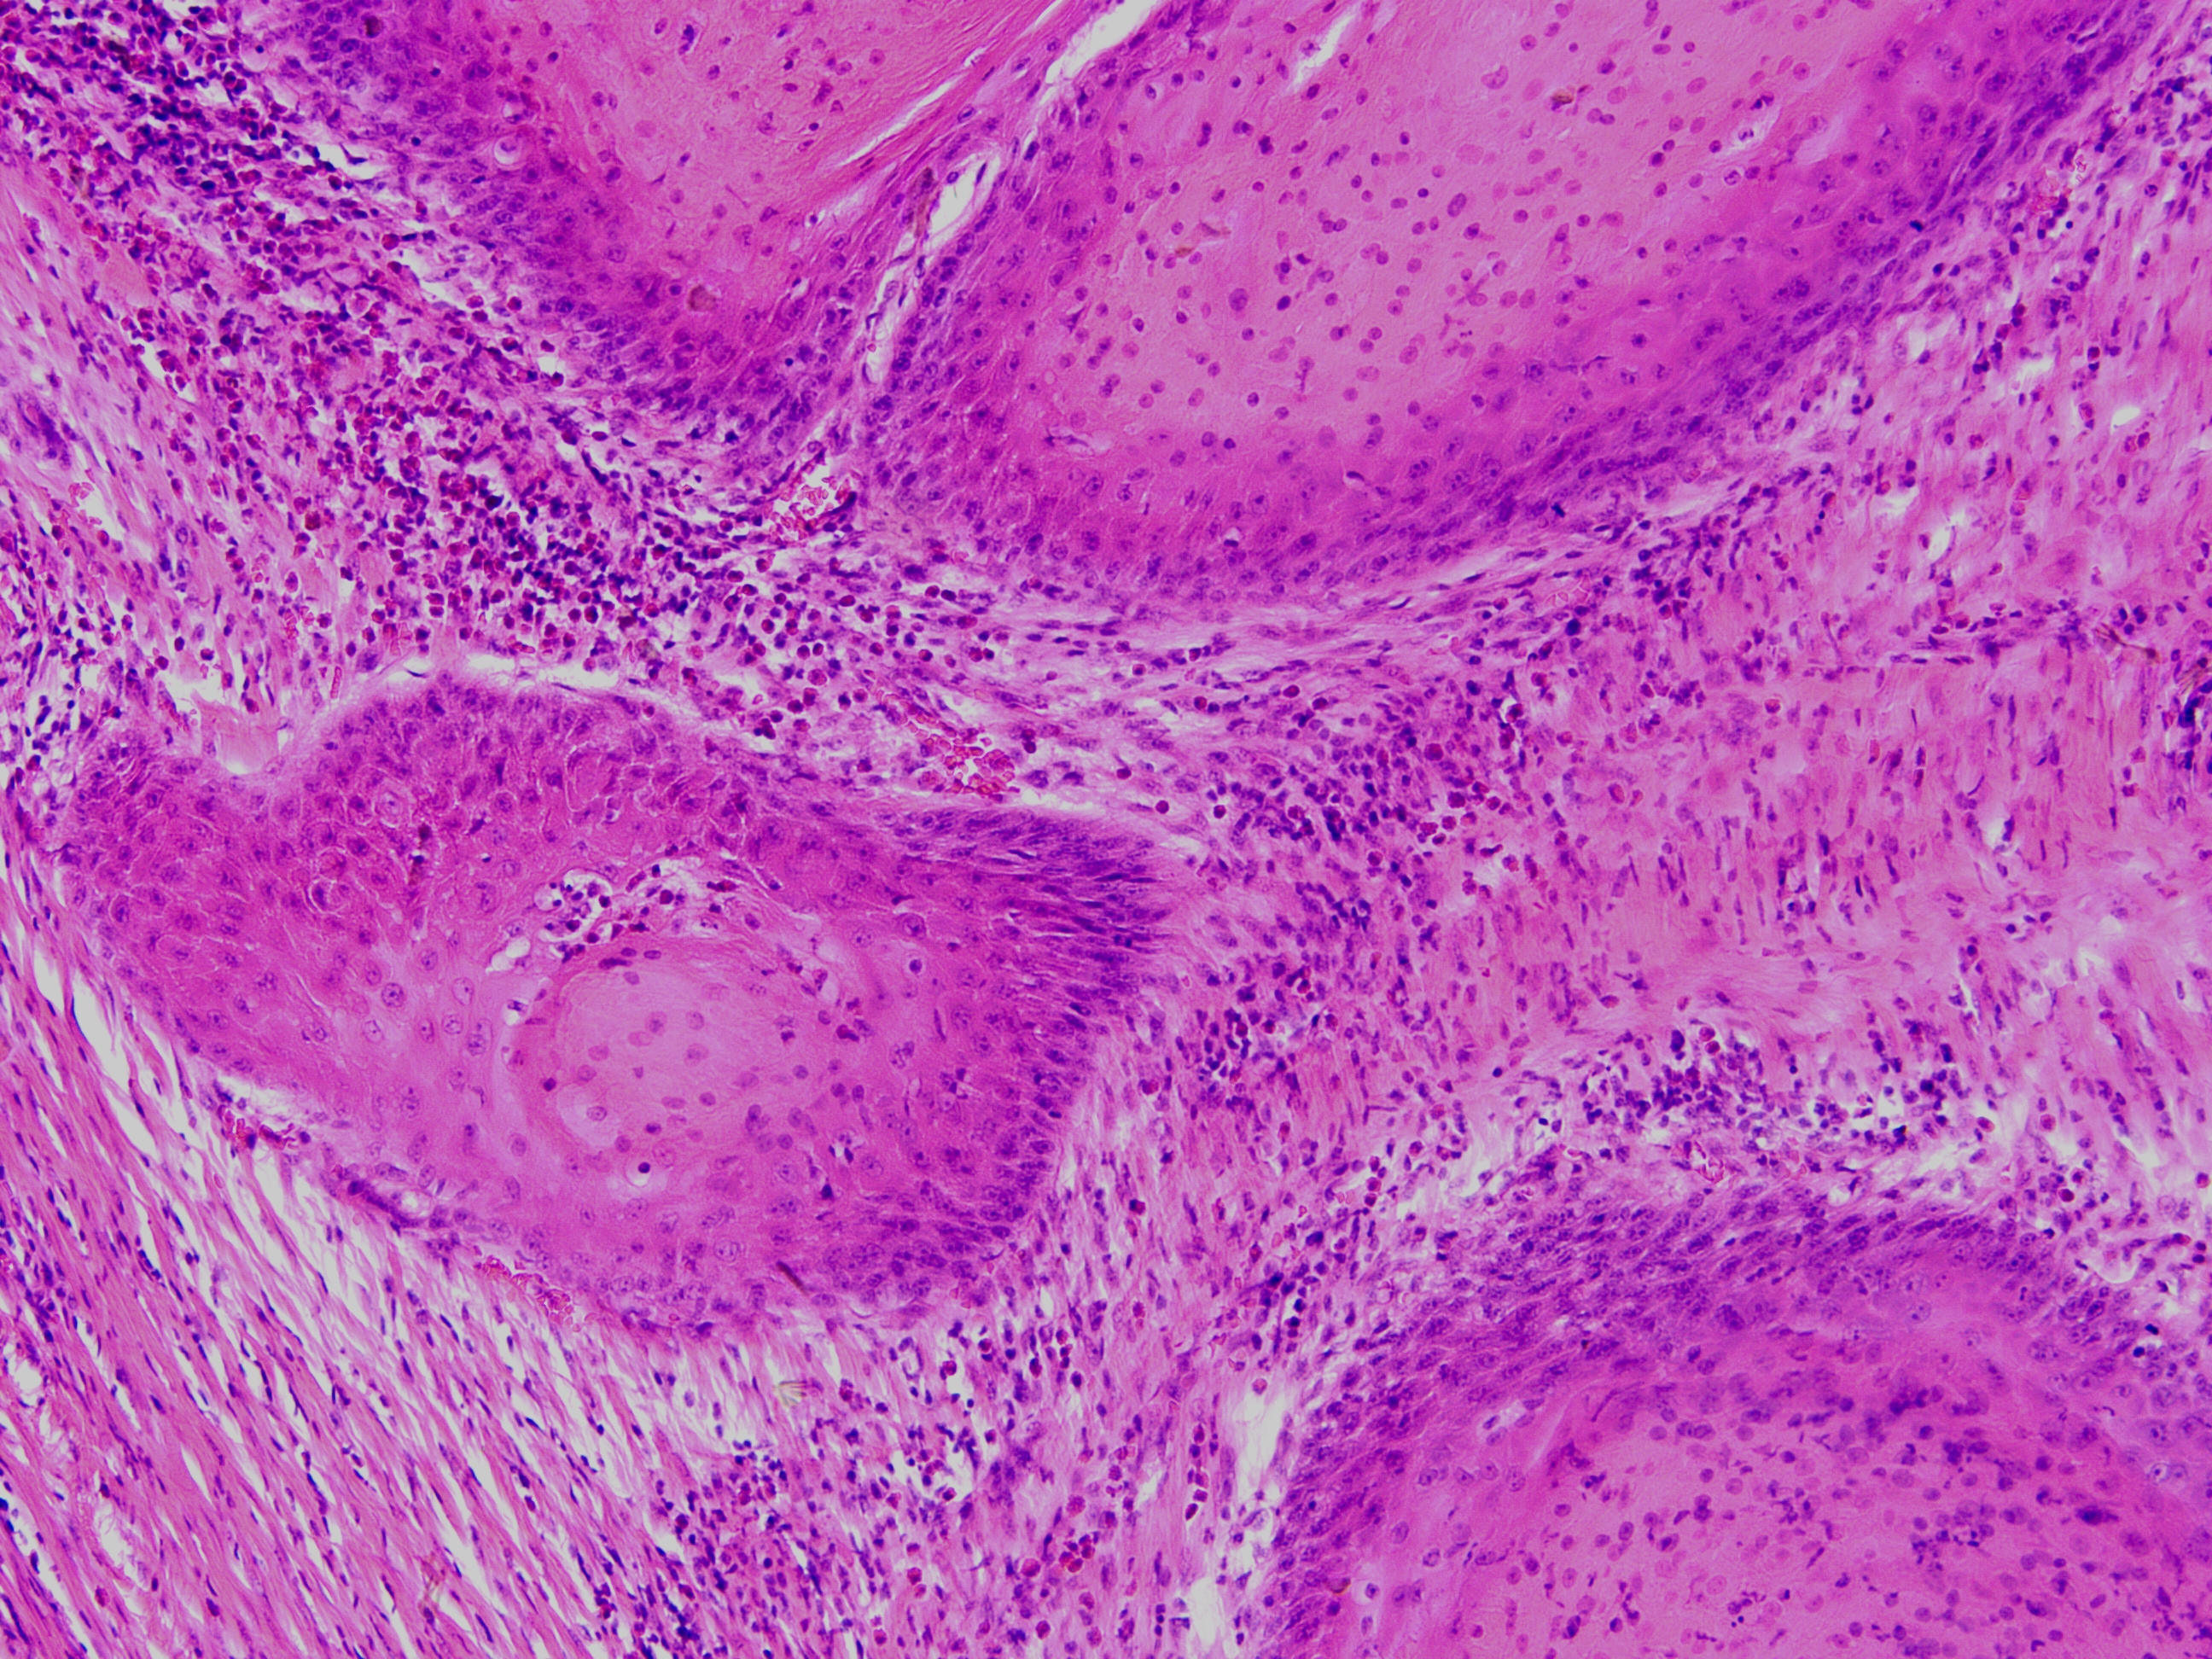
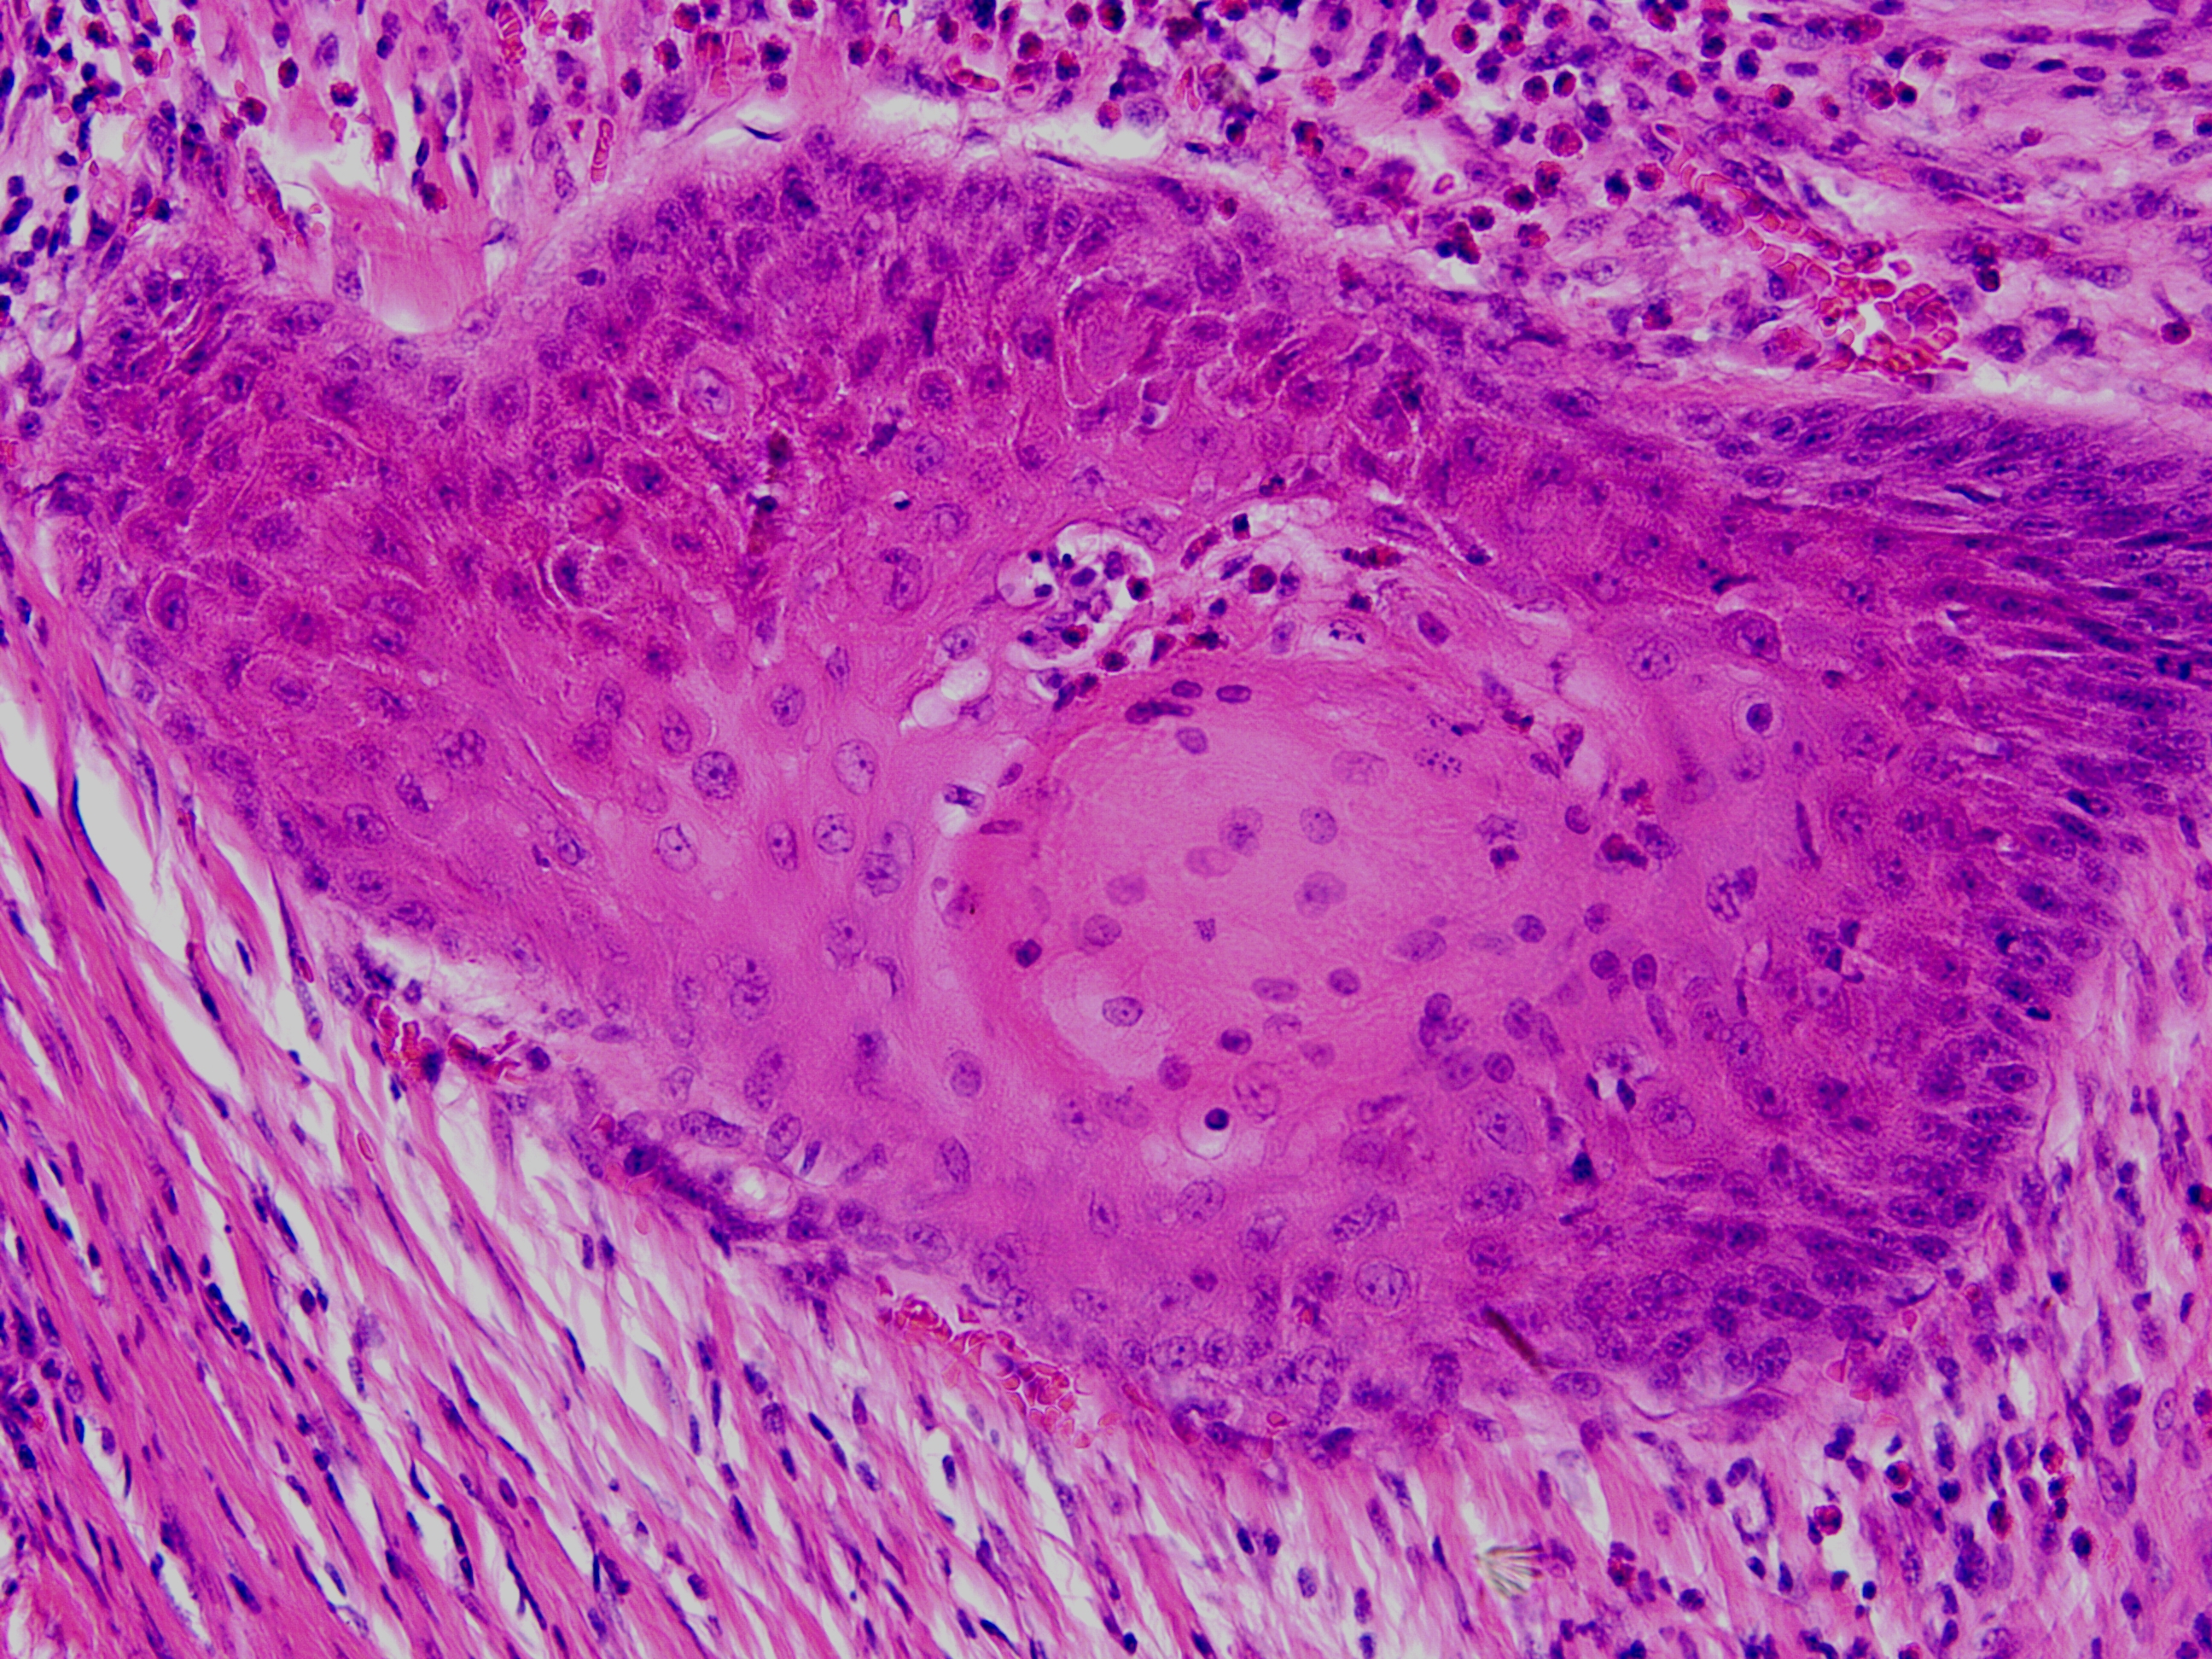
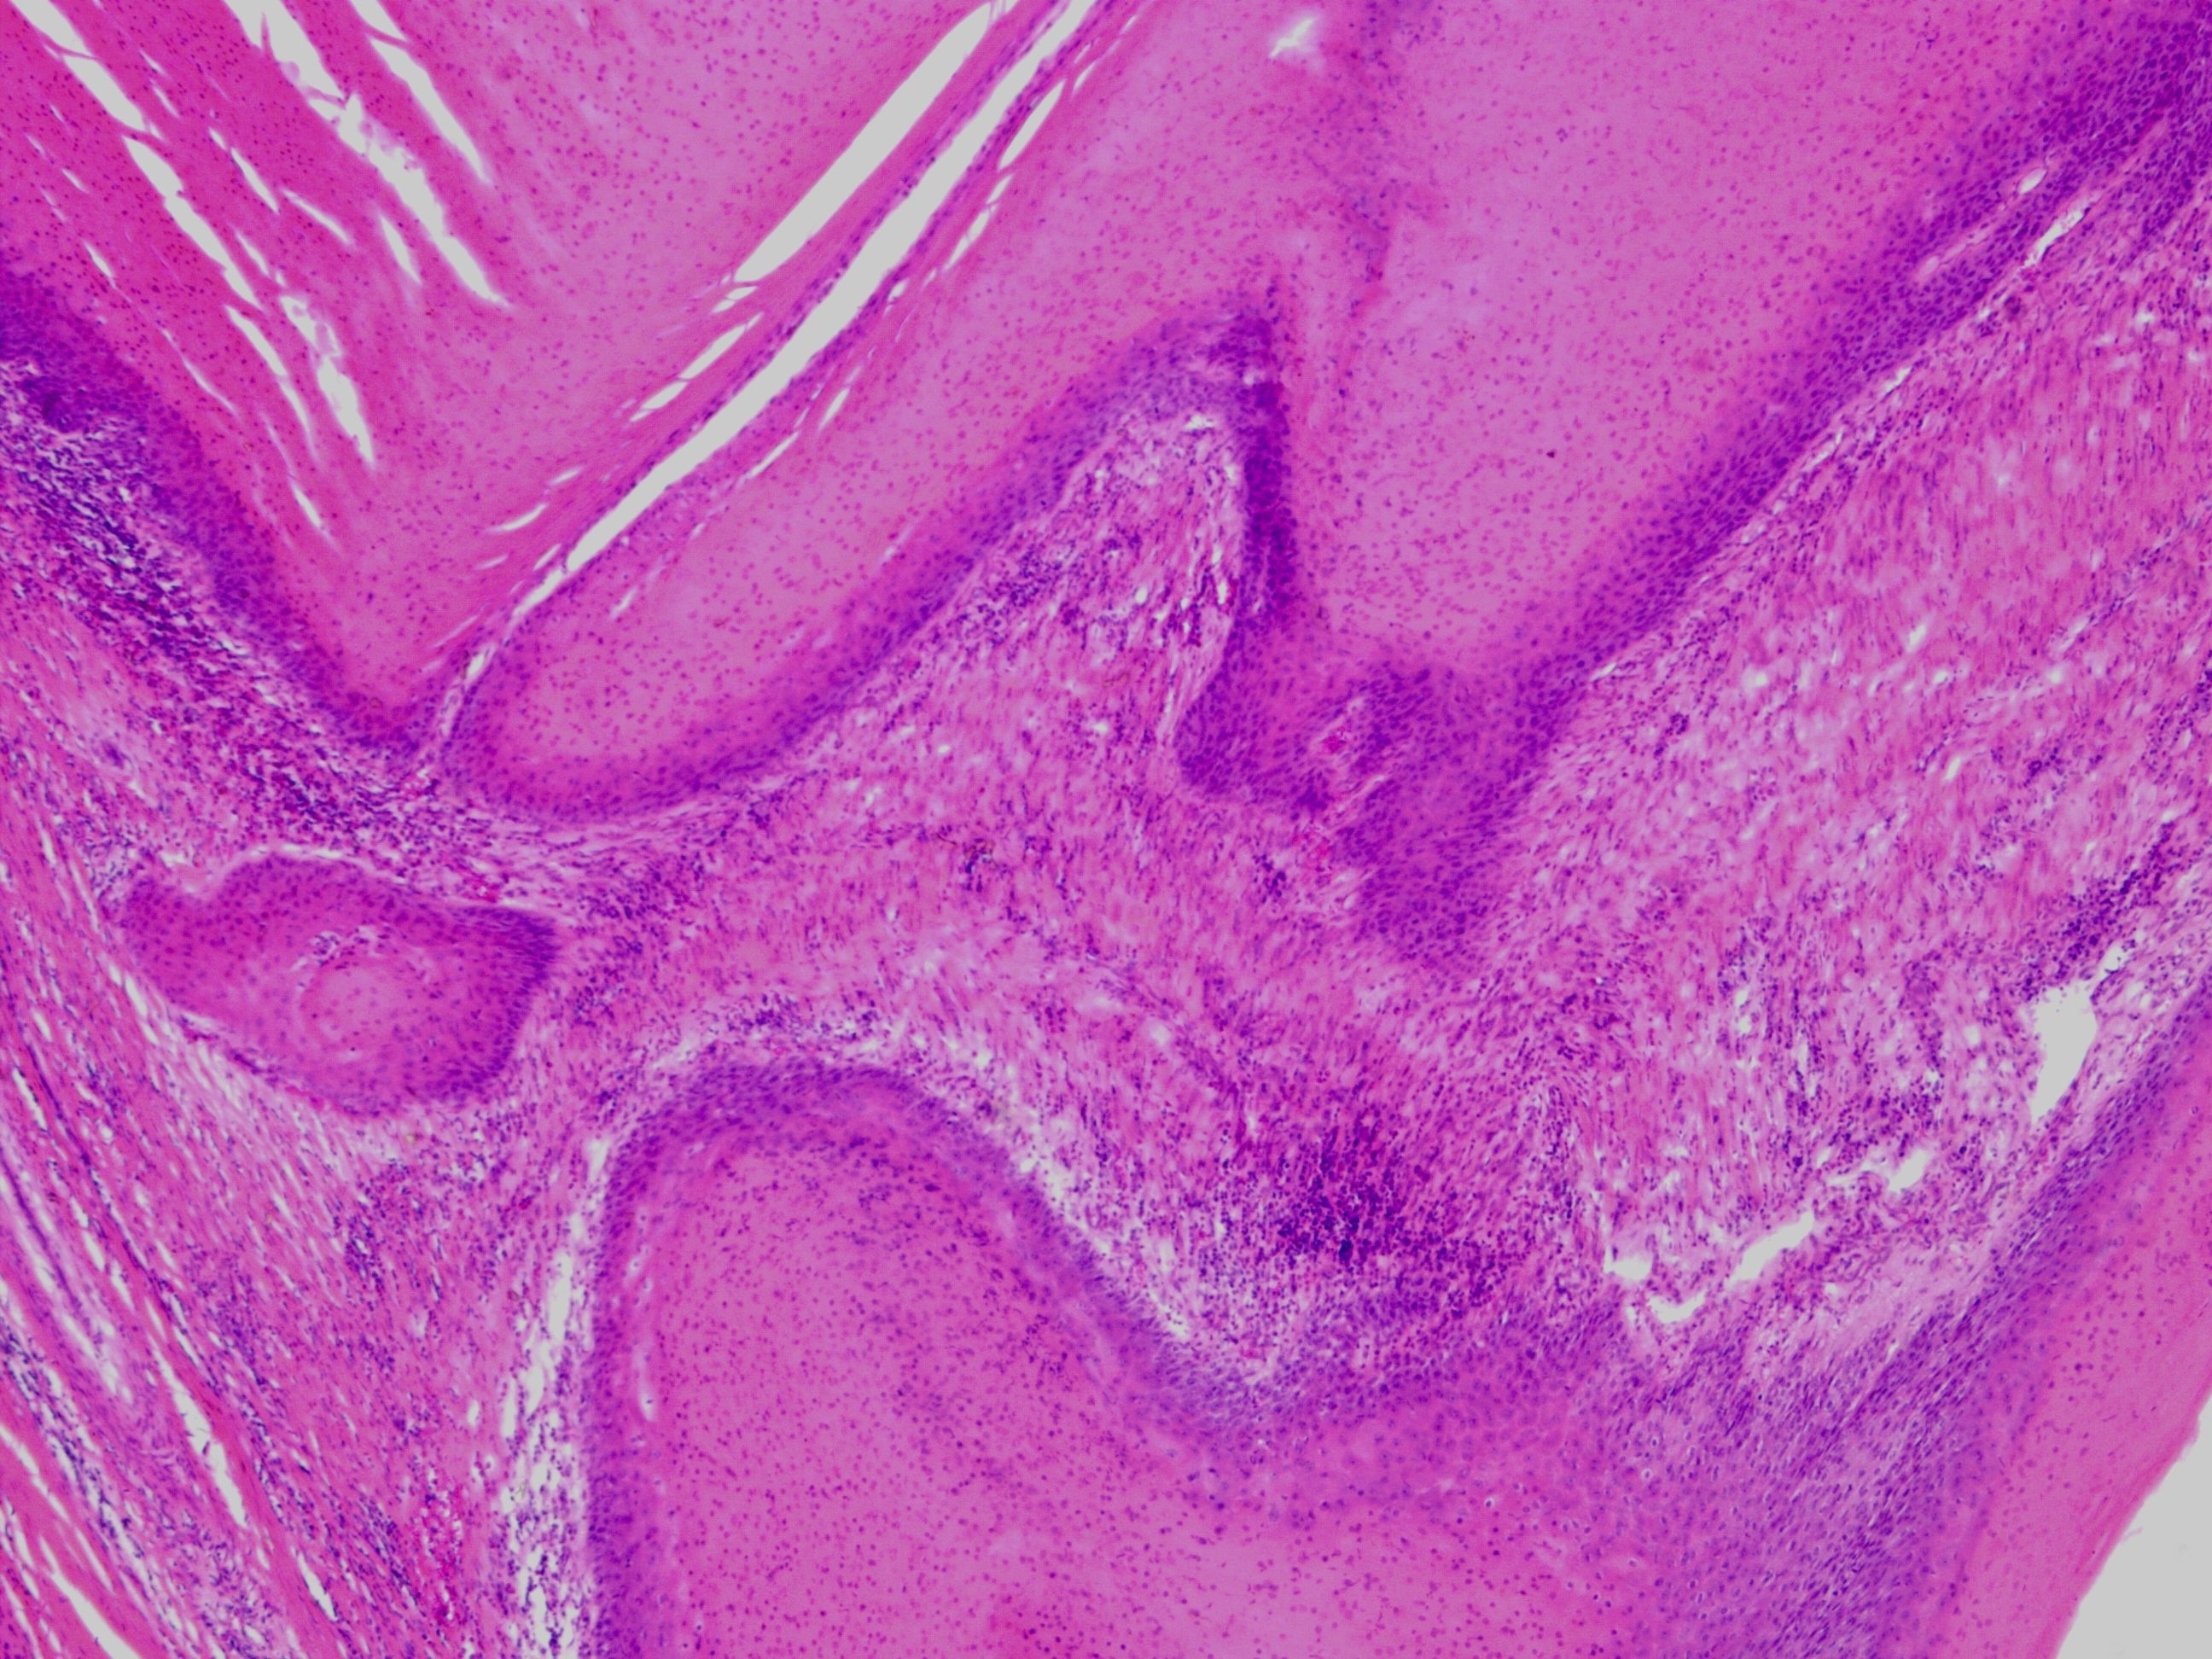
H&E-stained tissue from a patient who had surgery for a lesion of the gingiva or jaw. The photos show the tumor with objectives of 10×, 20× and 4×, in that order.
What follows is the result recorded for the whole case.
Diagnosis: squamous cell carcinoma
Differentiation: well differentiated